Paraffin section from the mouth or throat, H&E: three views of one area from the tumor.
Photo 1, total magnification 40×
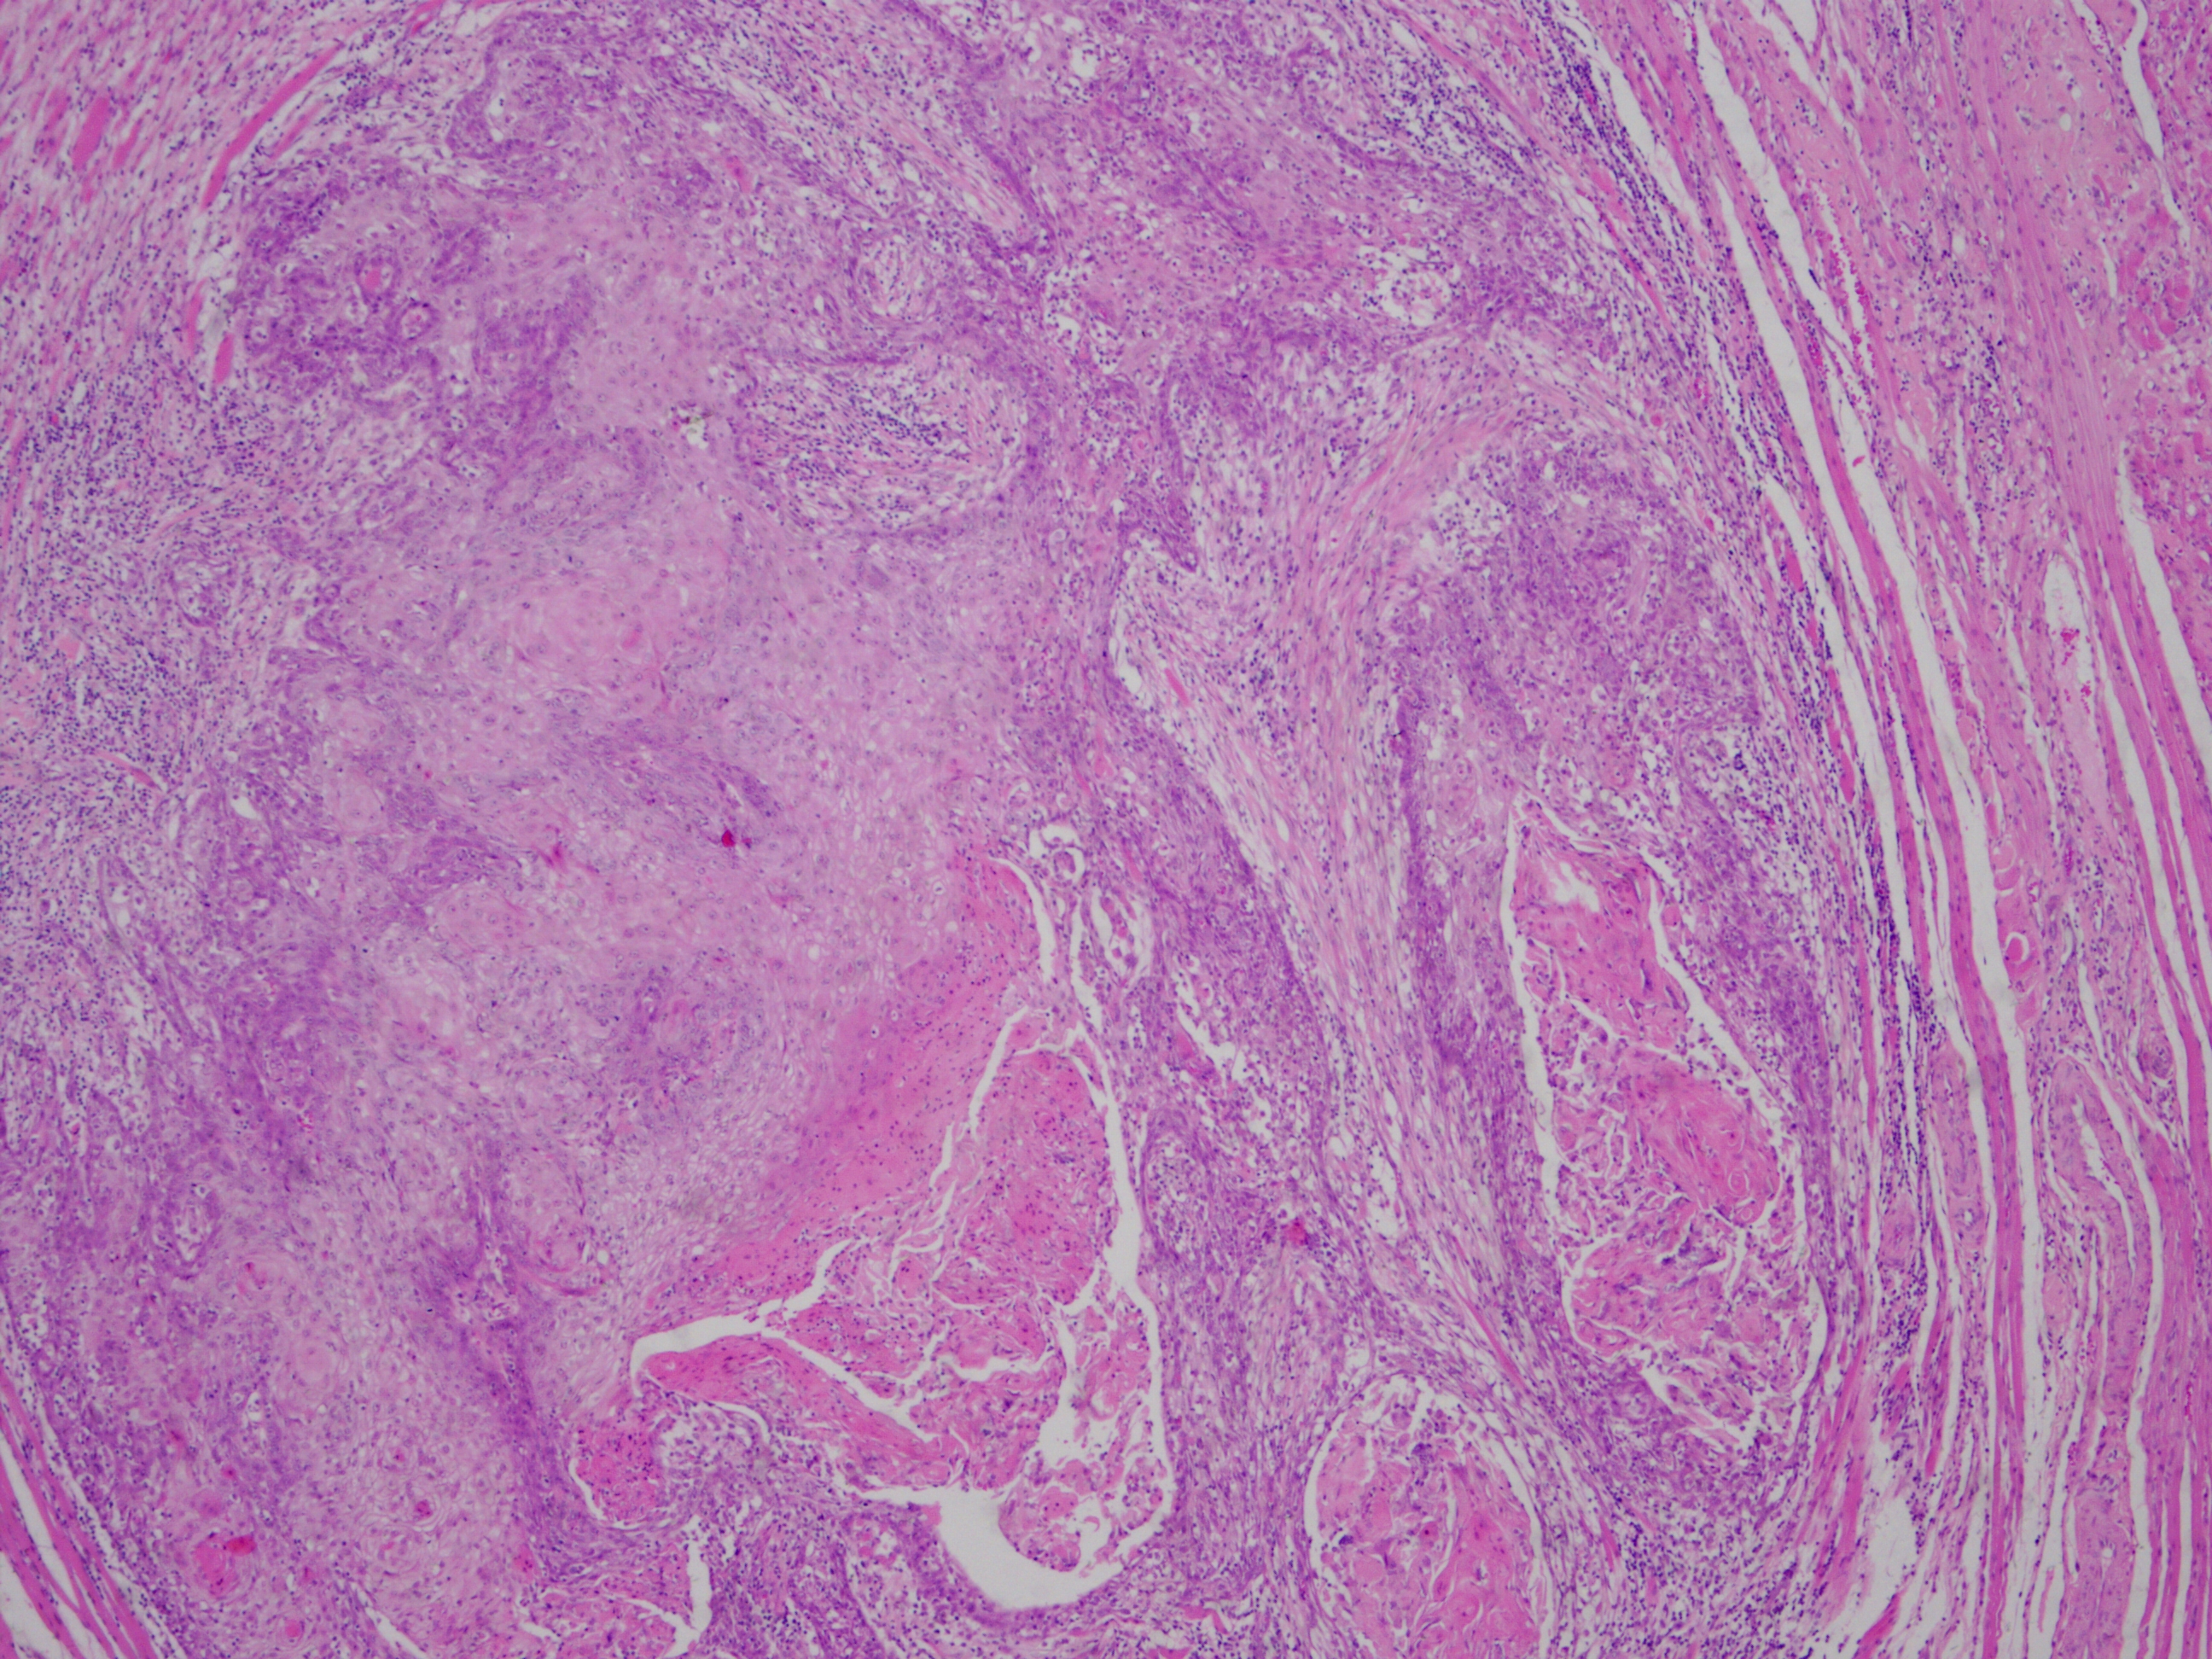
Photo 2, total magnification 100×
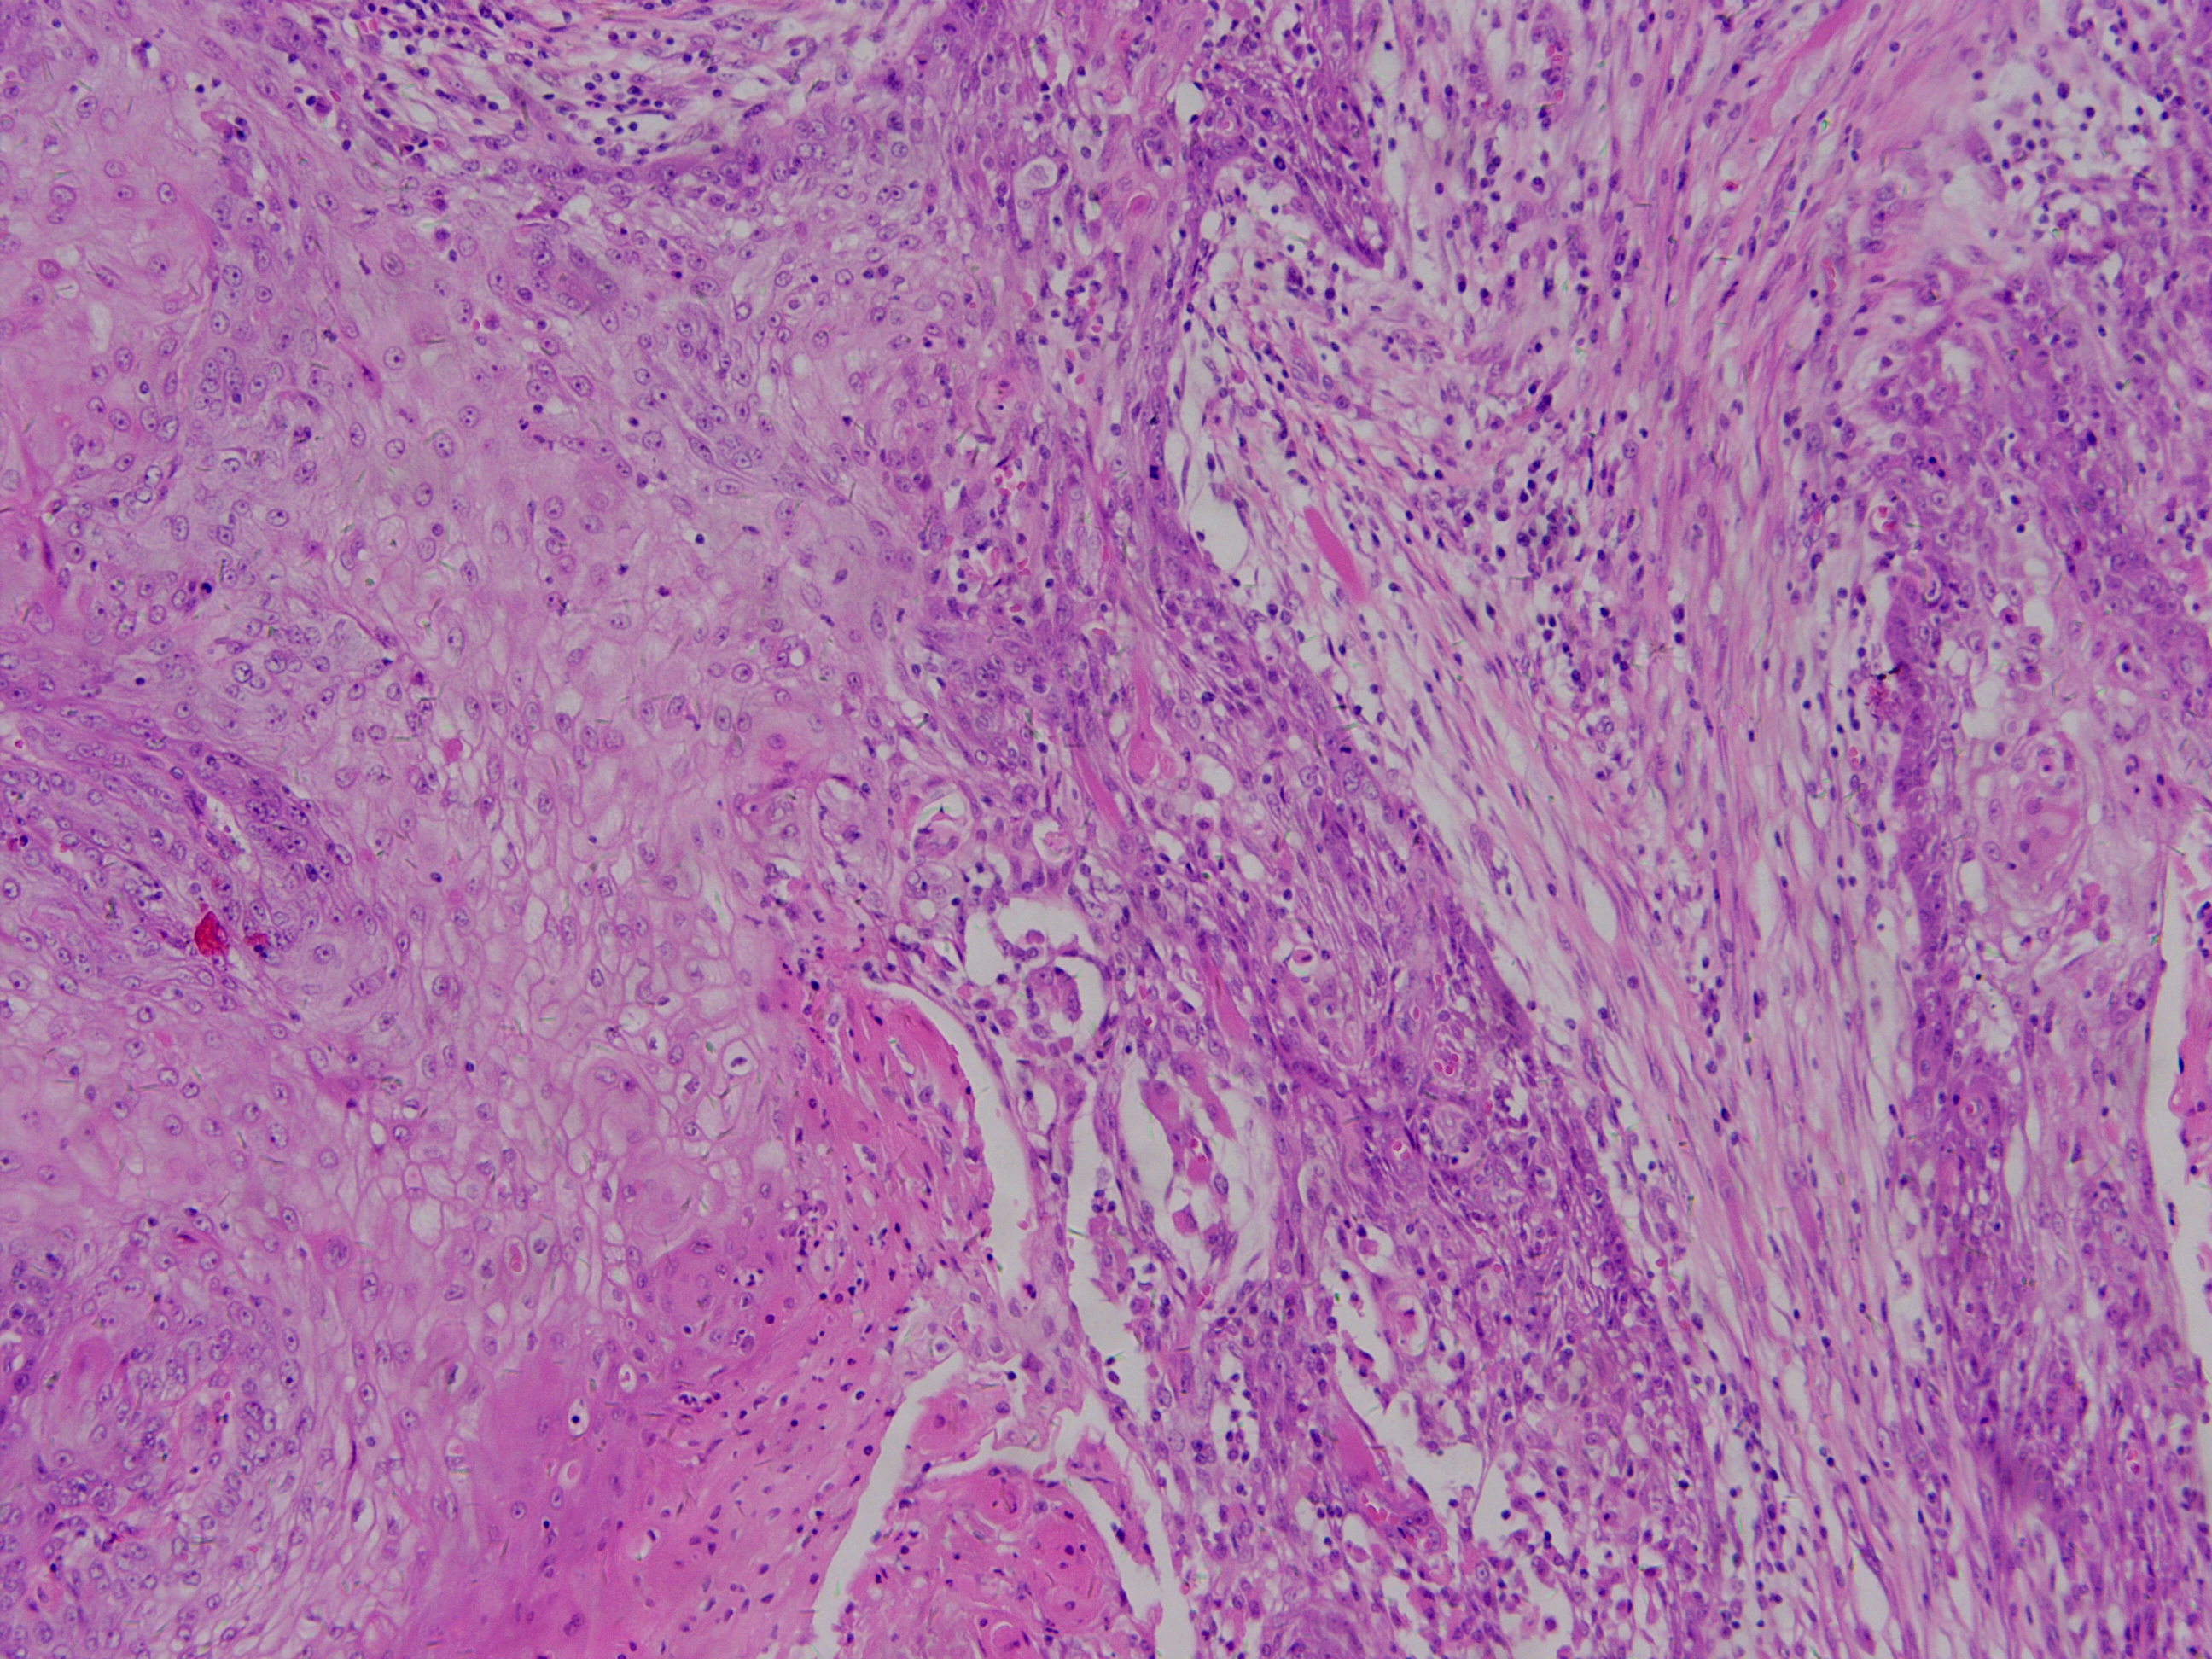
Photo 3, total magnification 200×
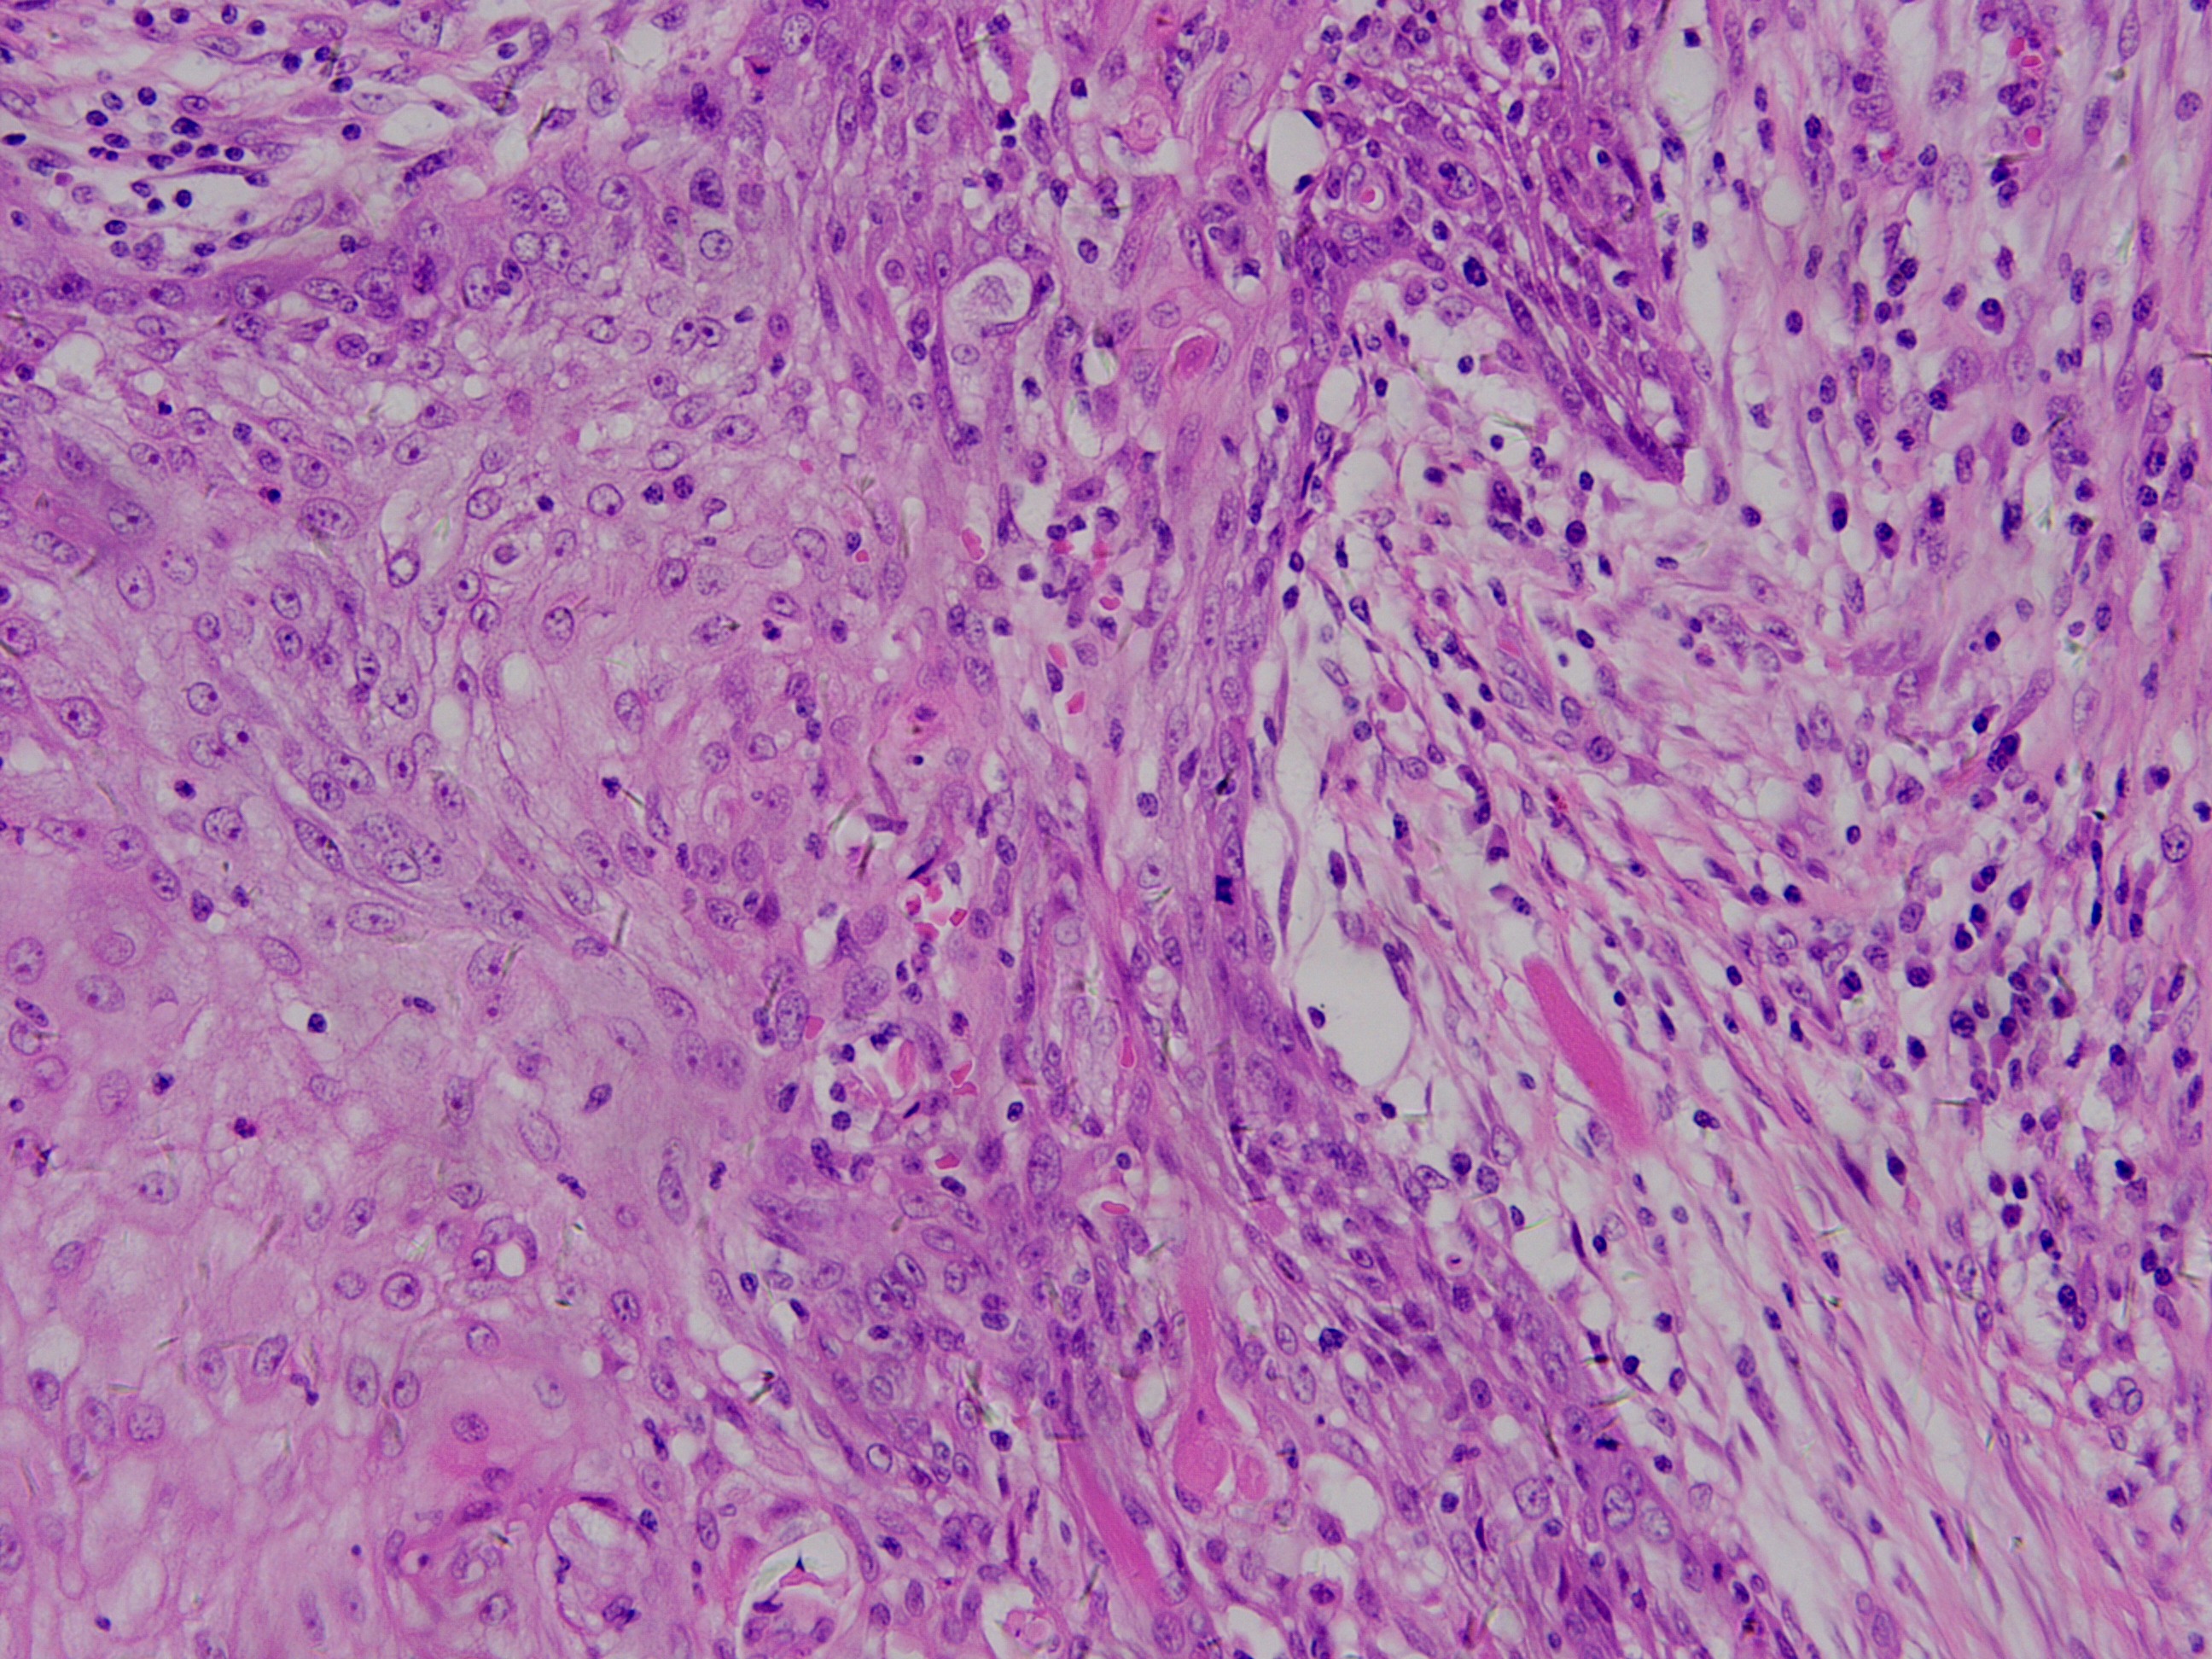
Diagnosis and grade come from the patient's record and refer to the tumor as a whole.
The recorded diagnosis is squamous cell carcinoma, well differentiated.